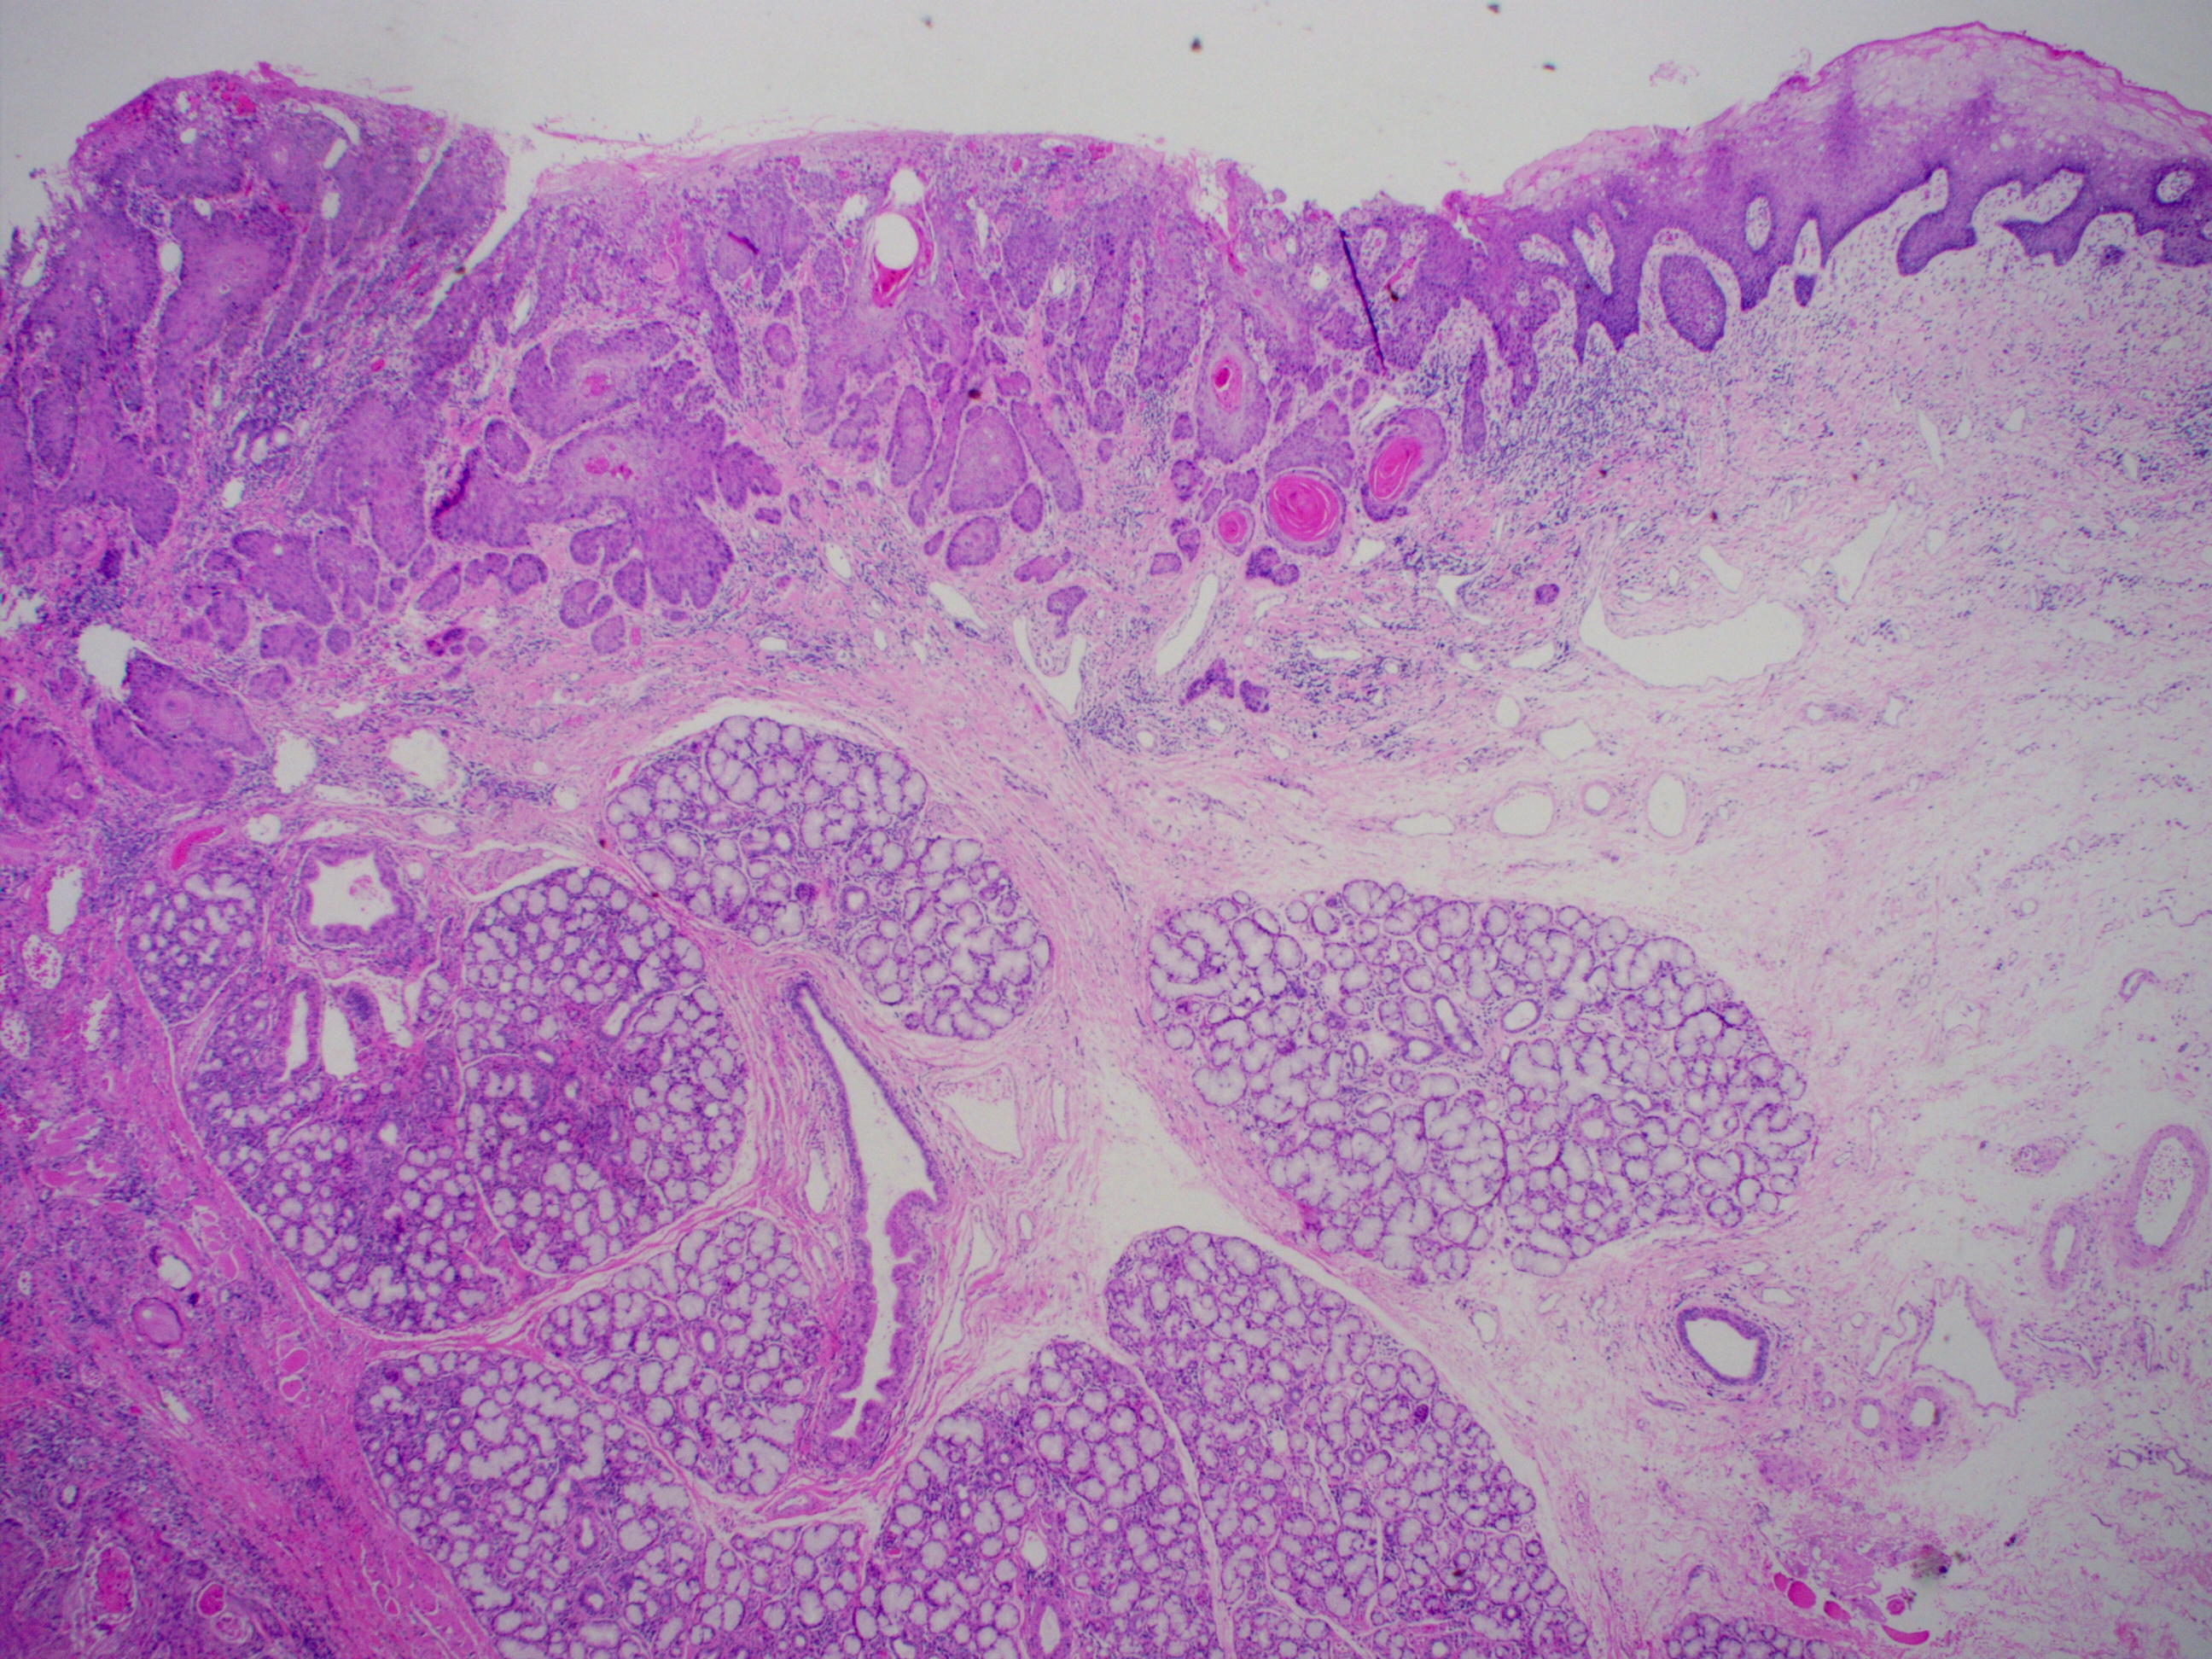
Above: original magnification x20.
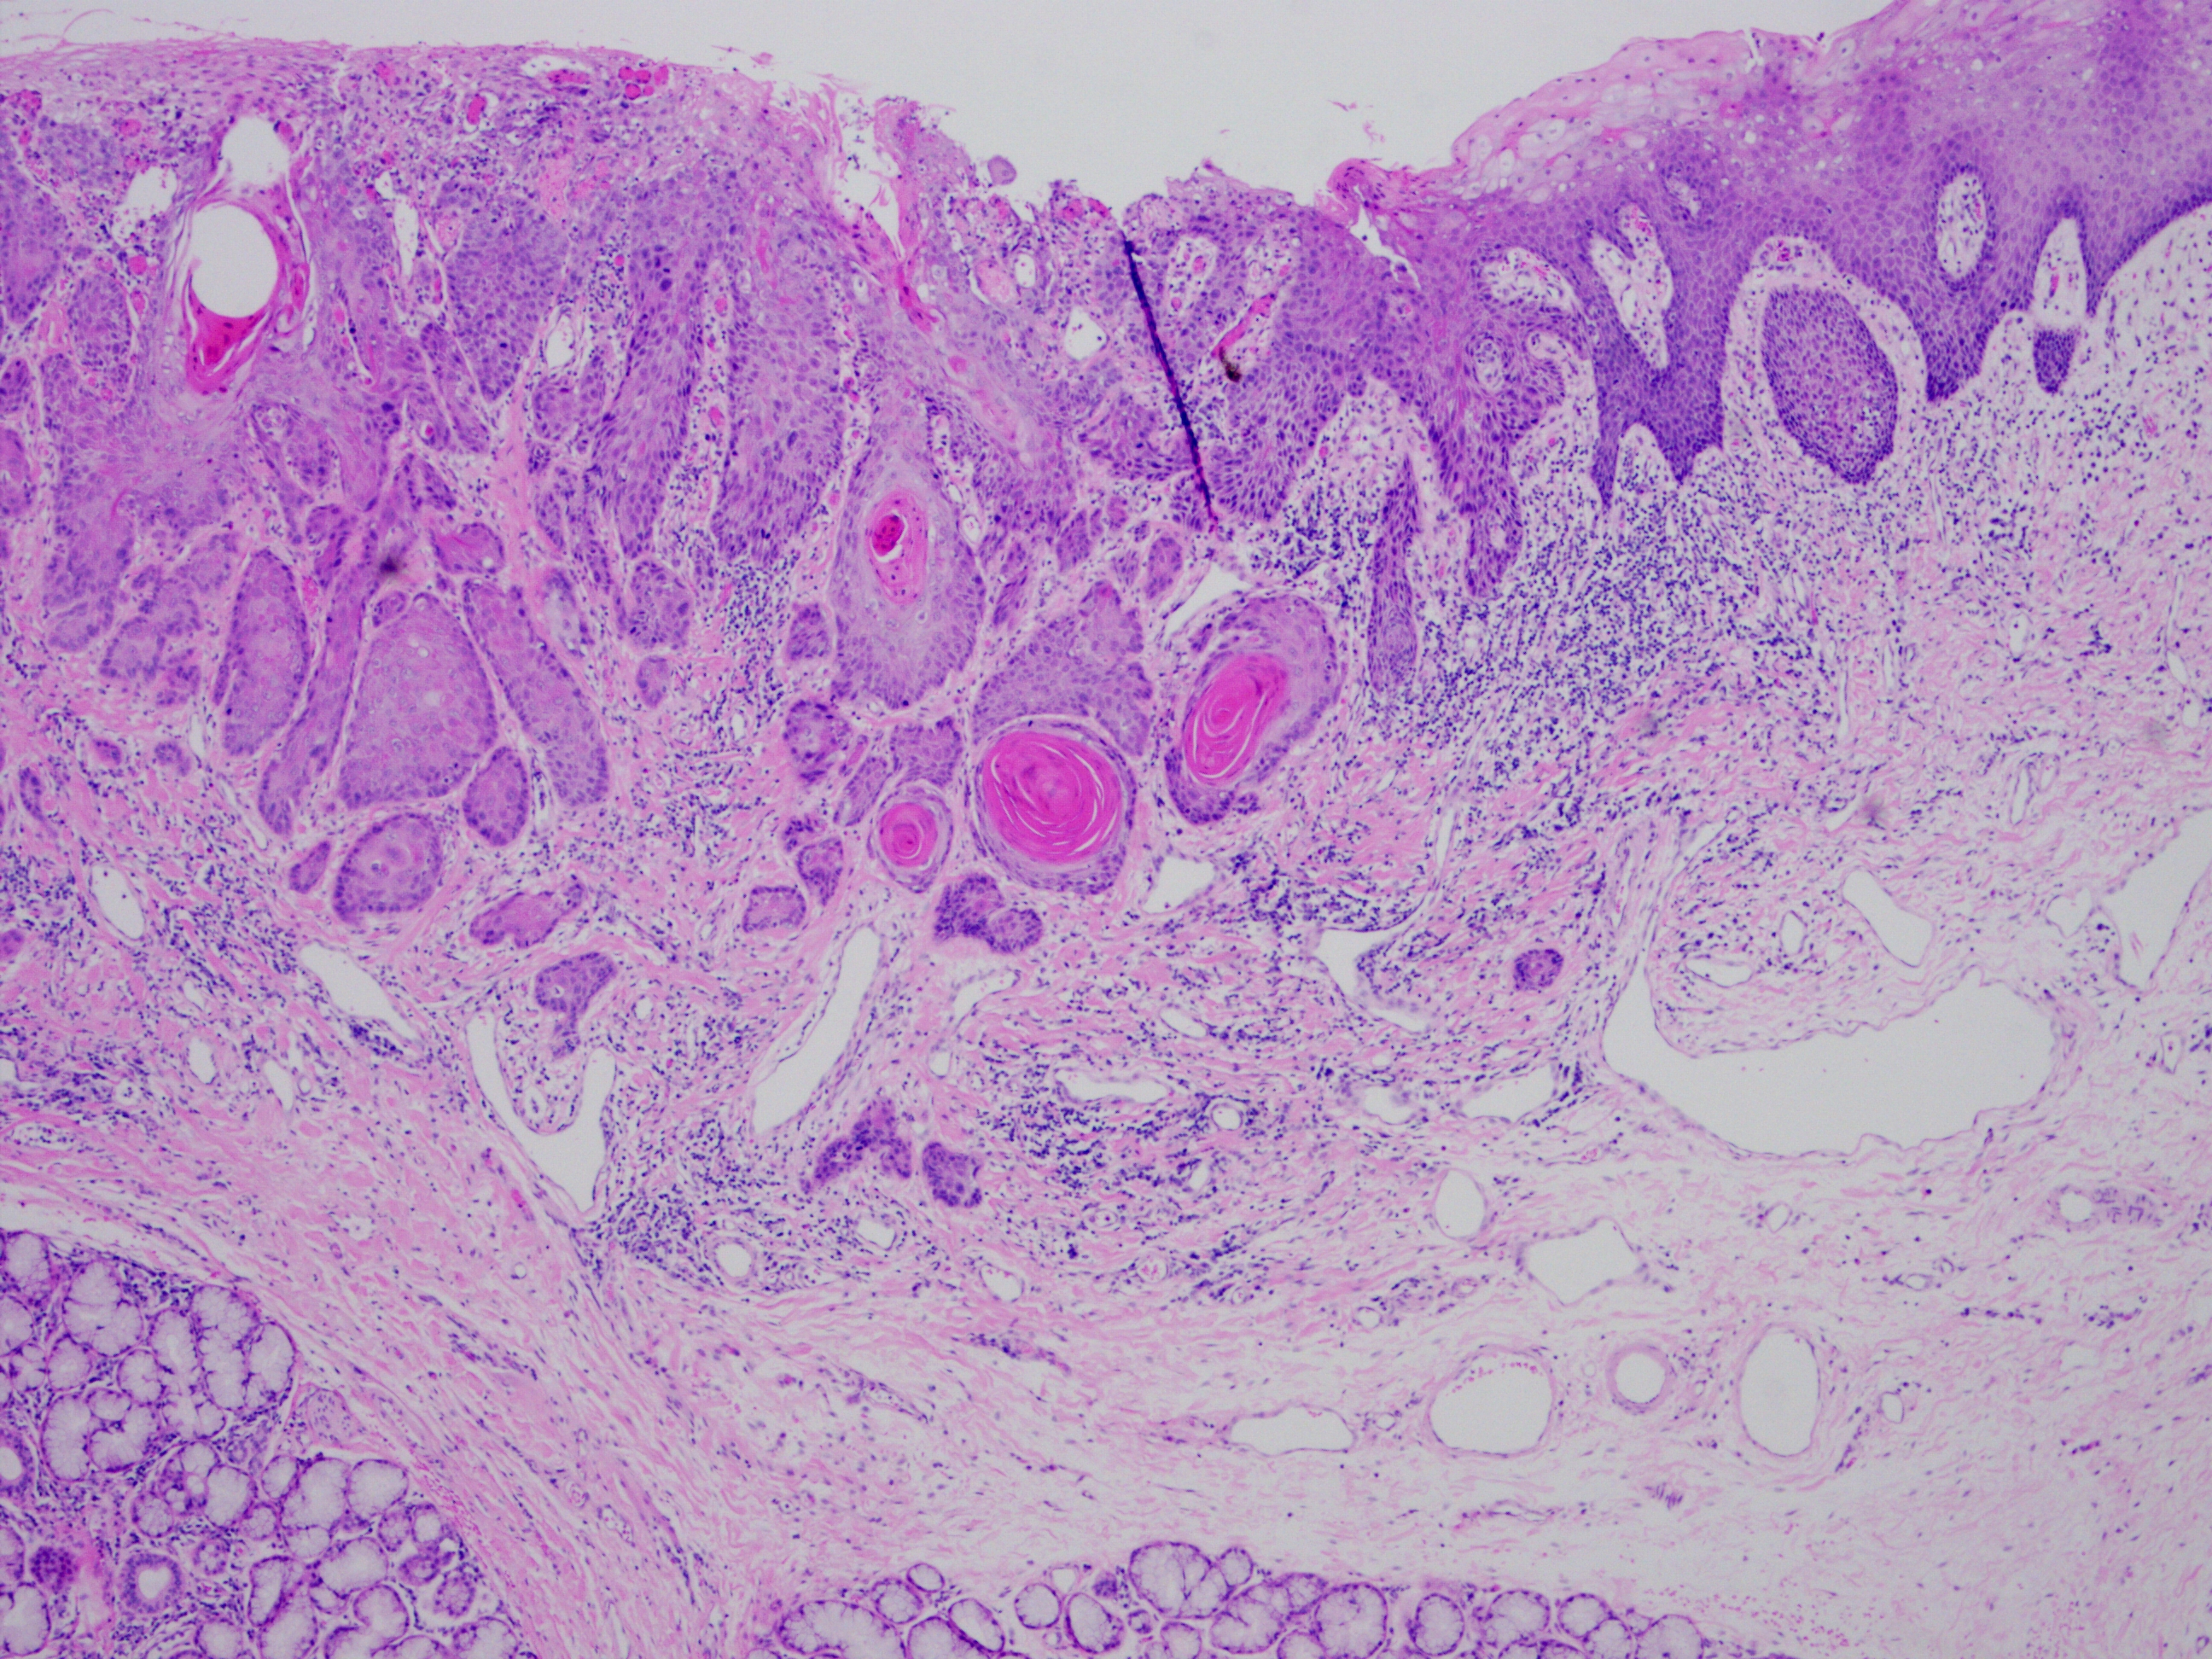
Above: original magnification x40.
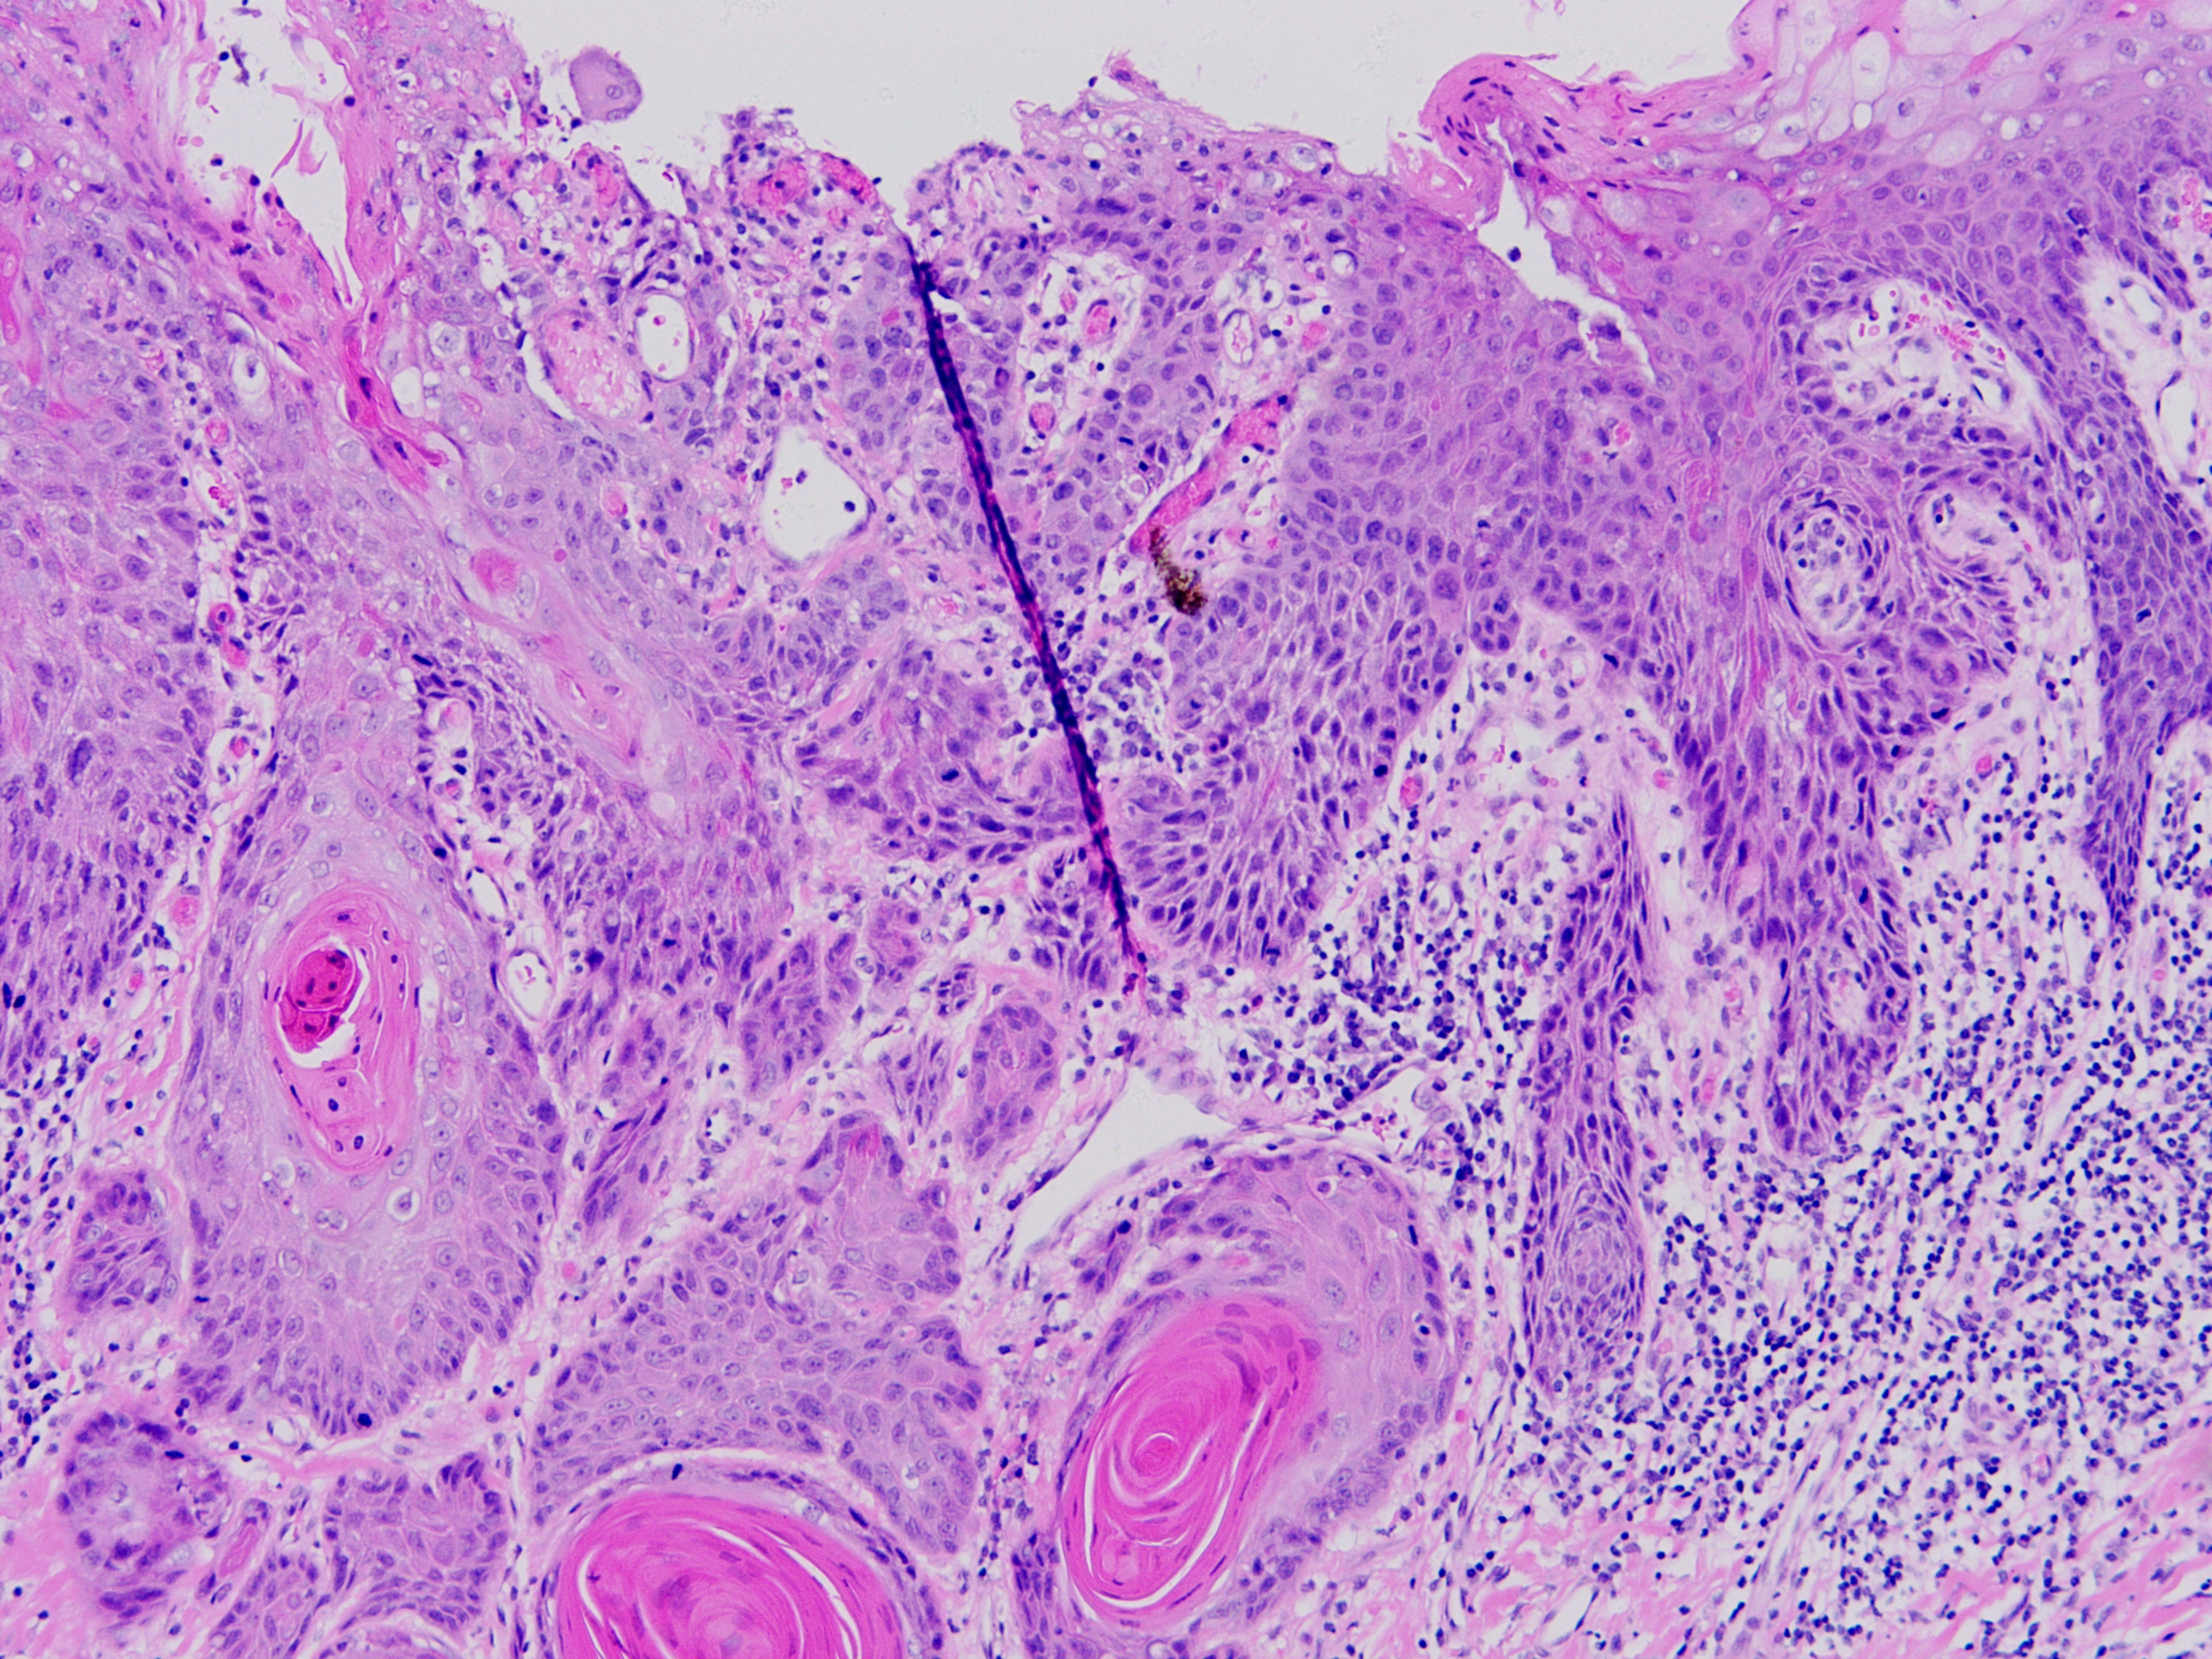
Above: original magnification x100.
Histology of a lesion of the oropharynx or palate (H&E). The pathologist photographed the lesion.
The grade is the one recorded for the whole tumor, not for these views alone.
The diagnosis is well differentiated squamous cell carcinoma (G1).